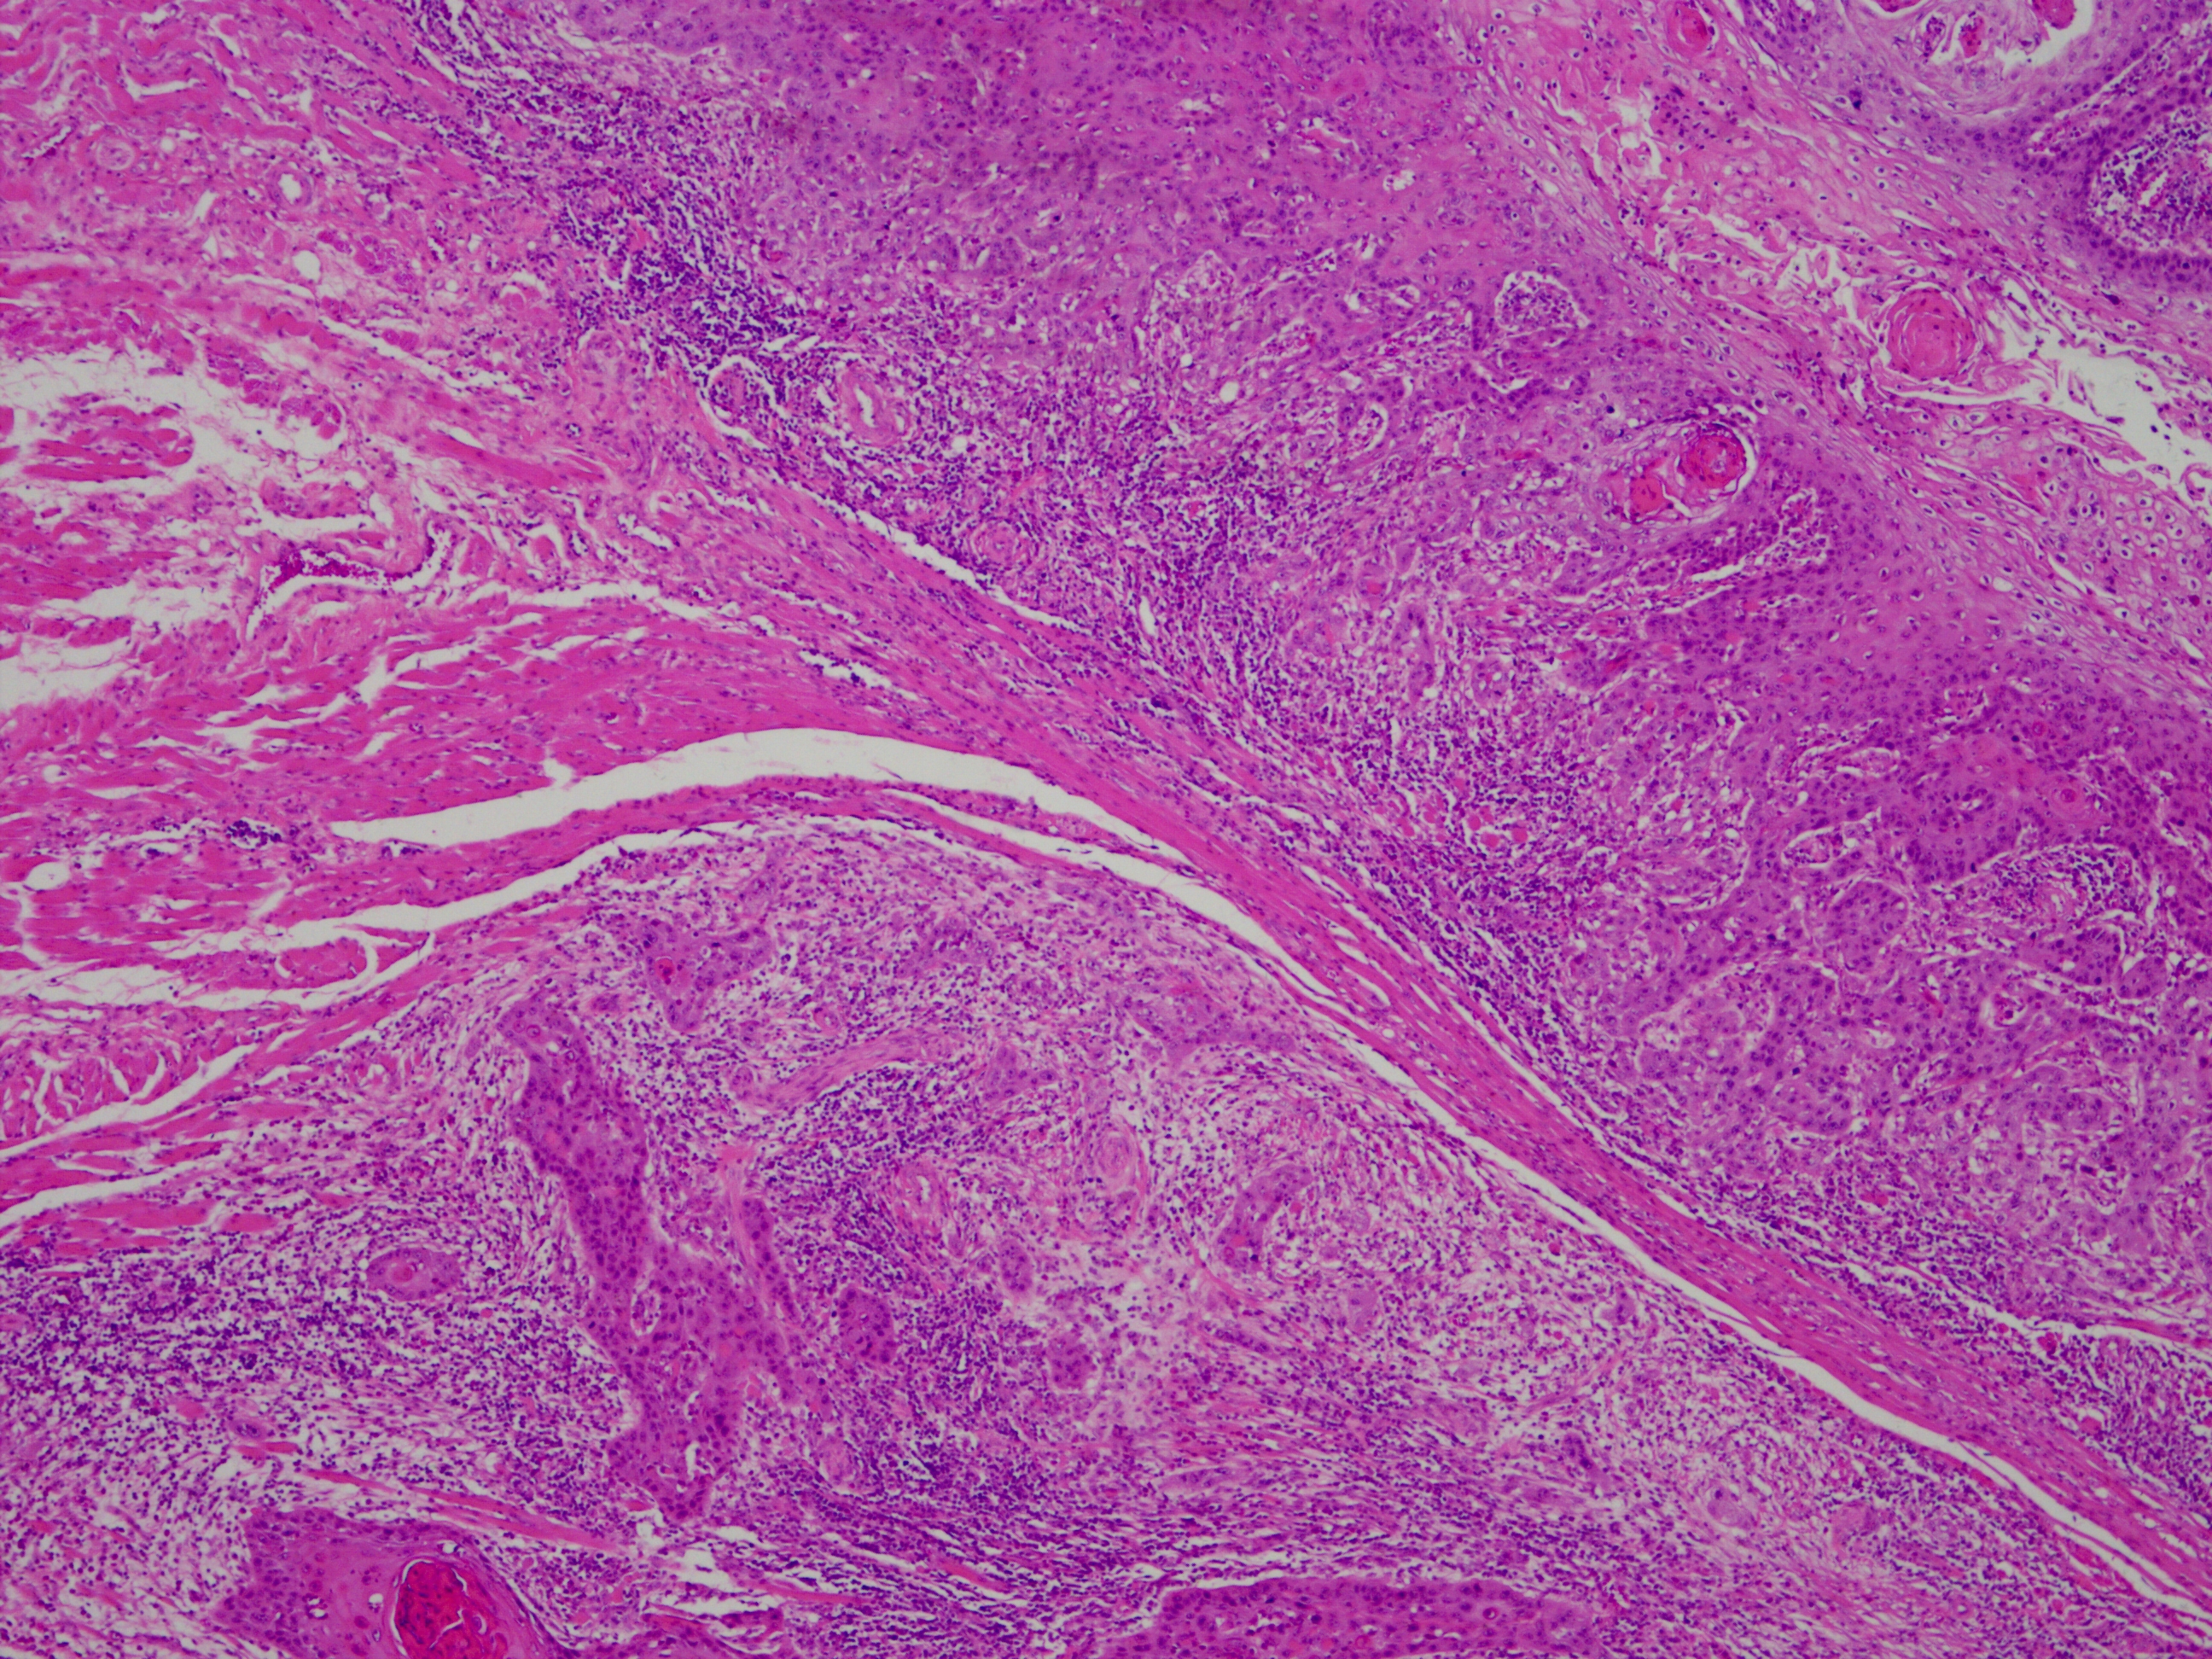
Figure 1. H&E, original magnification ×40.
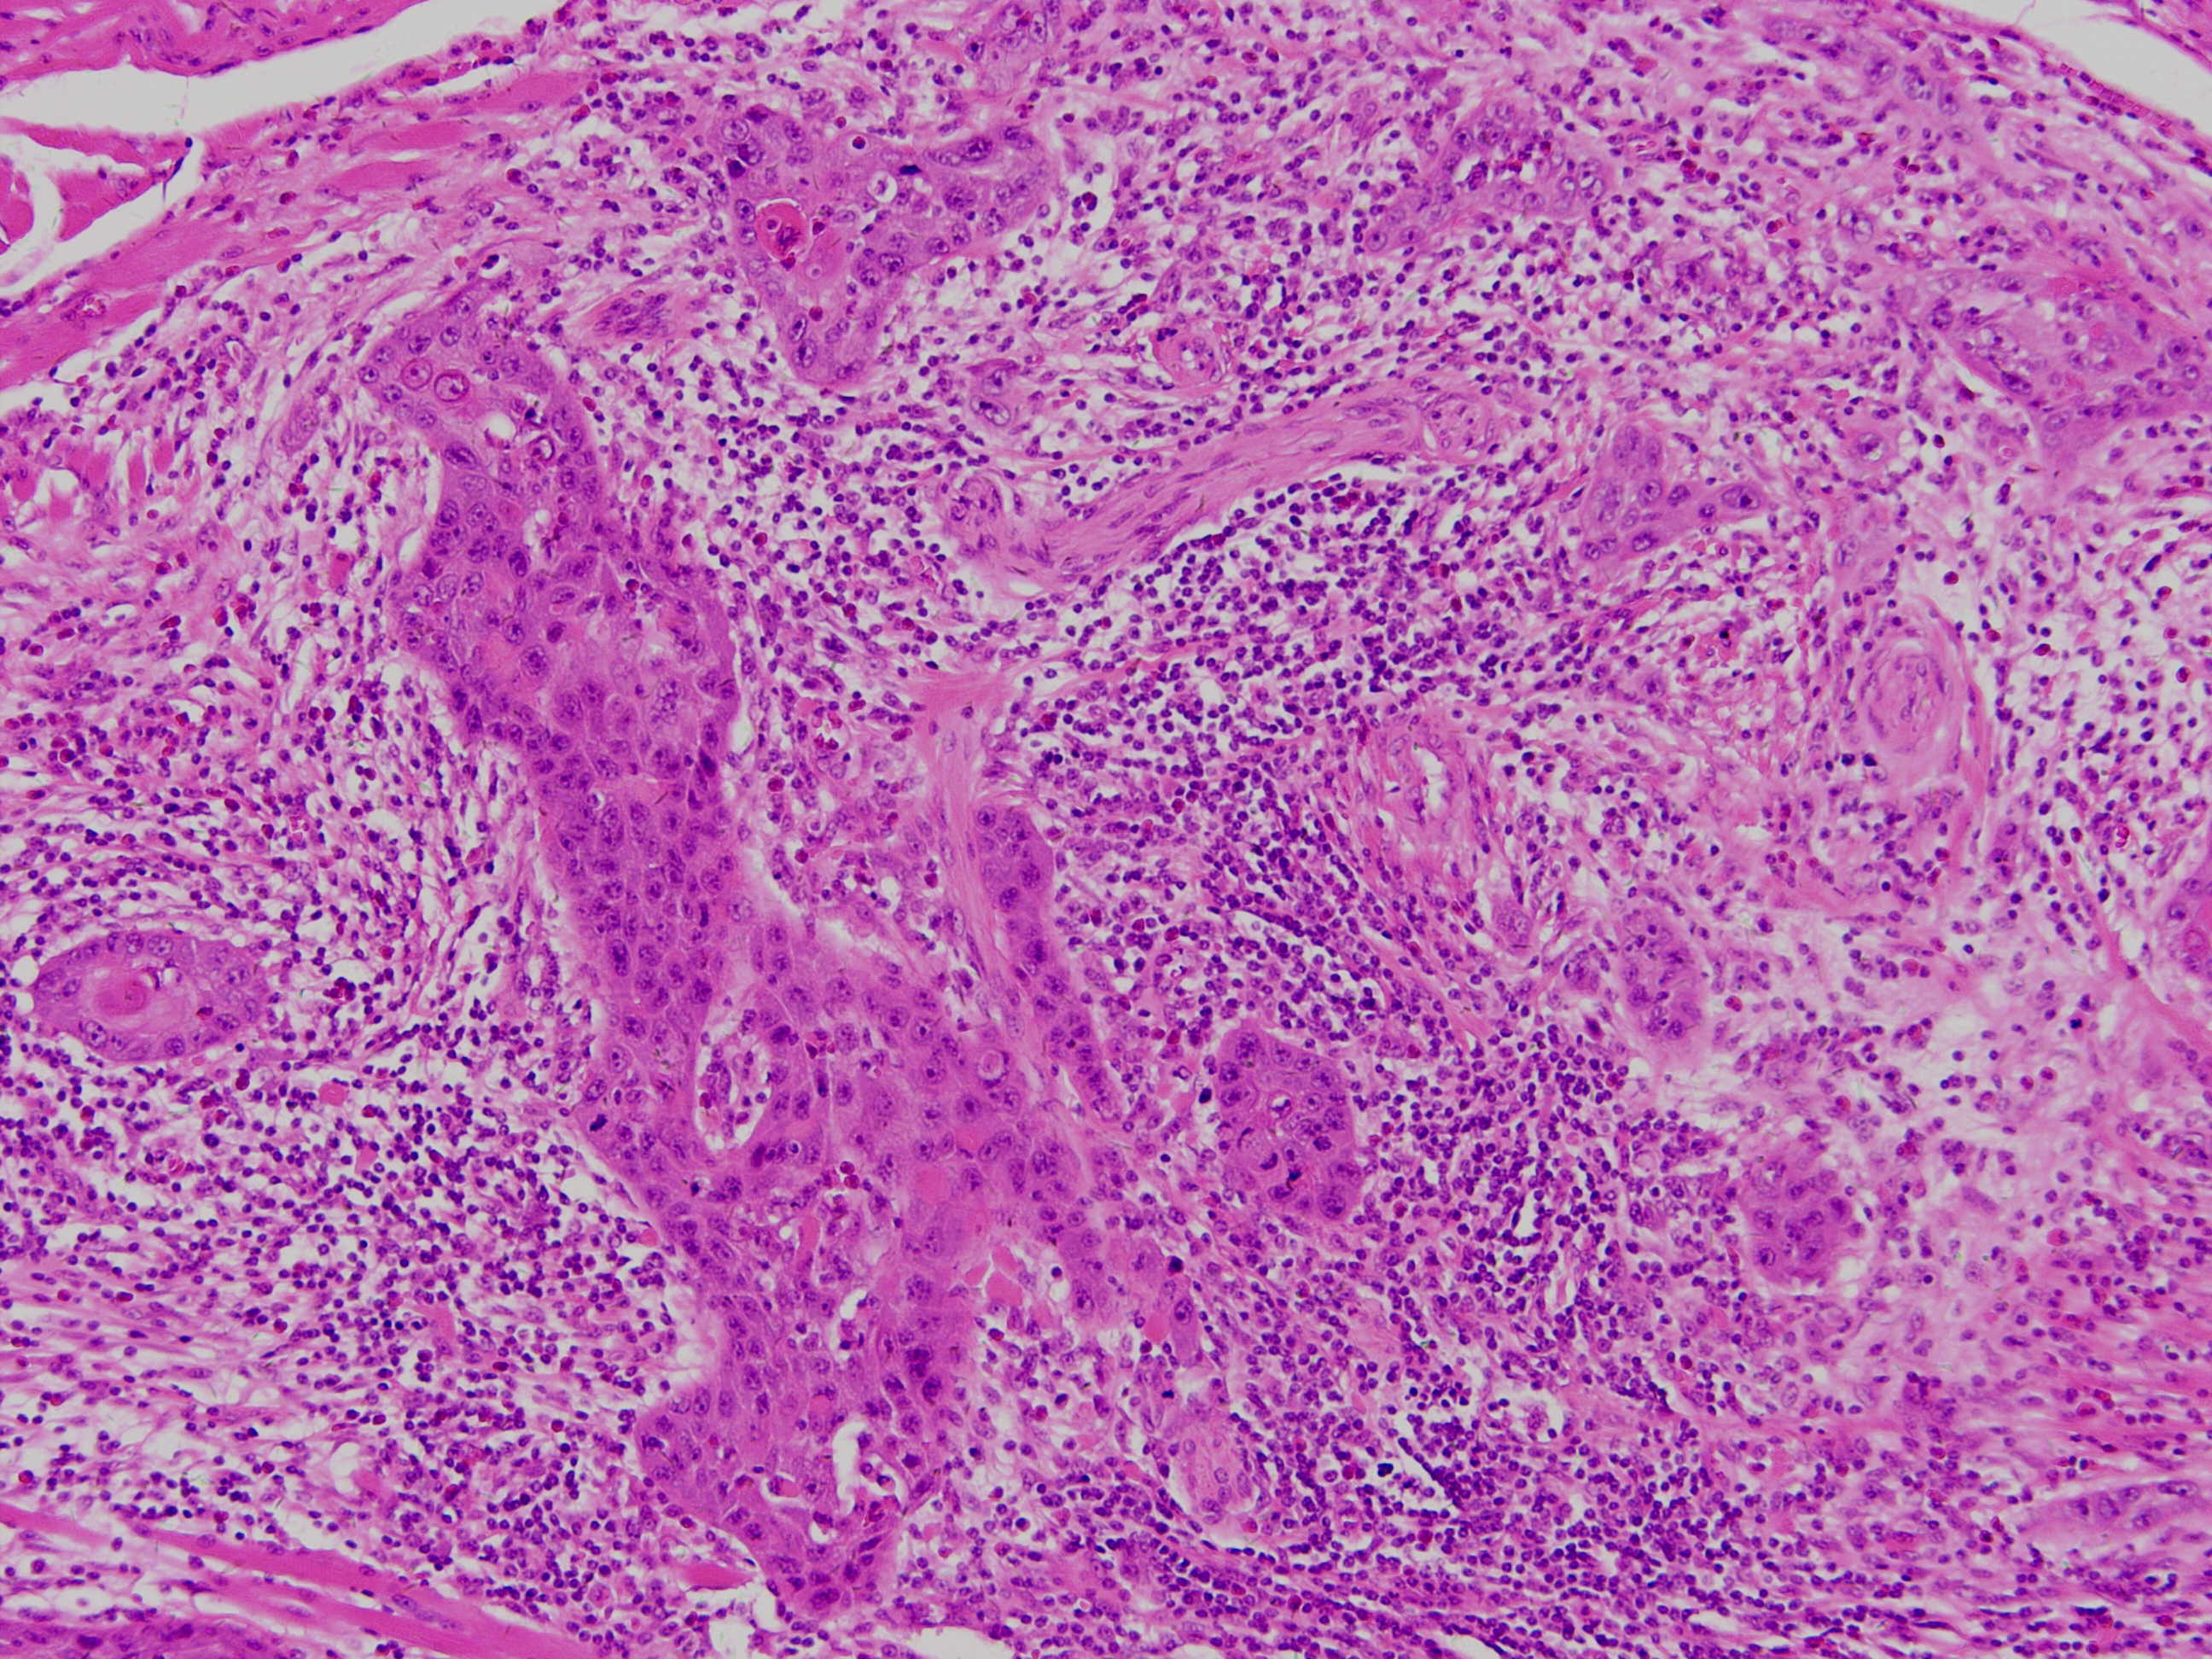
Figure 2. H&E, original magnification ×100.
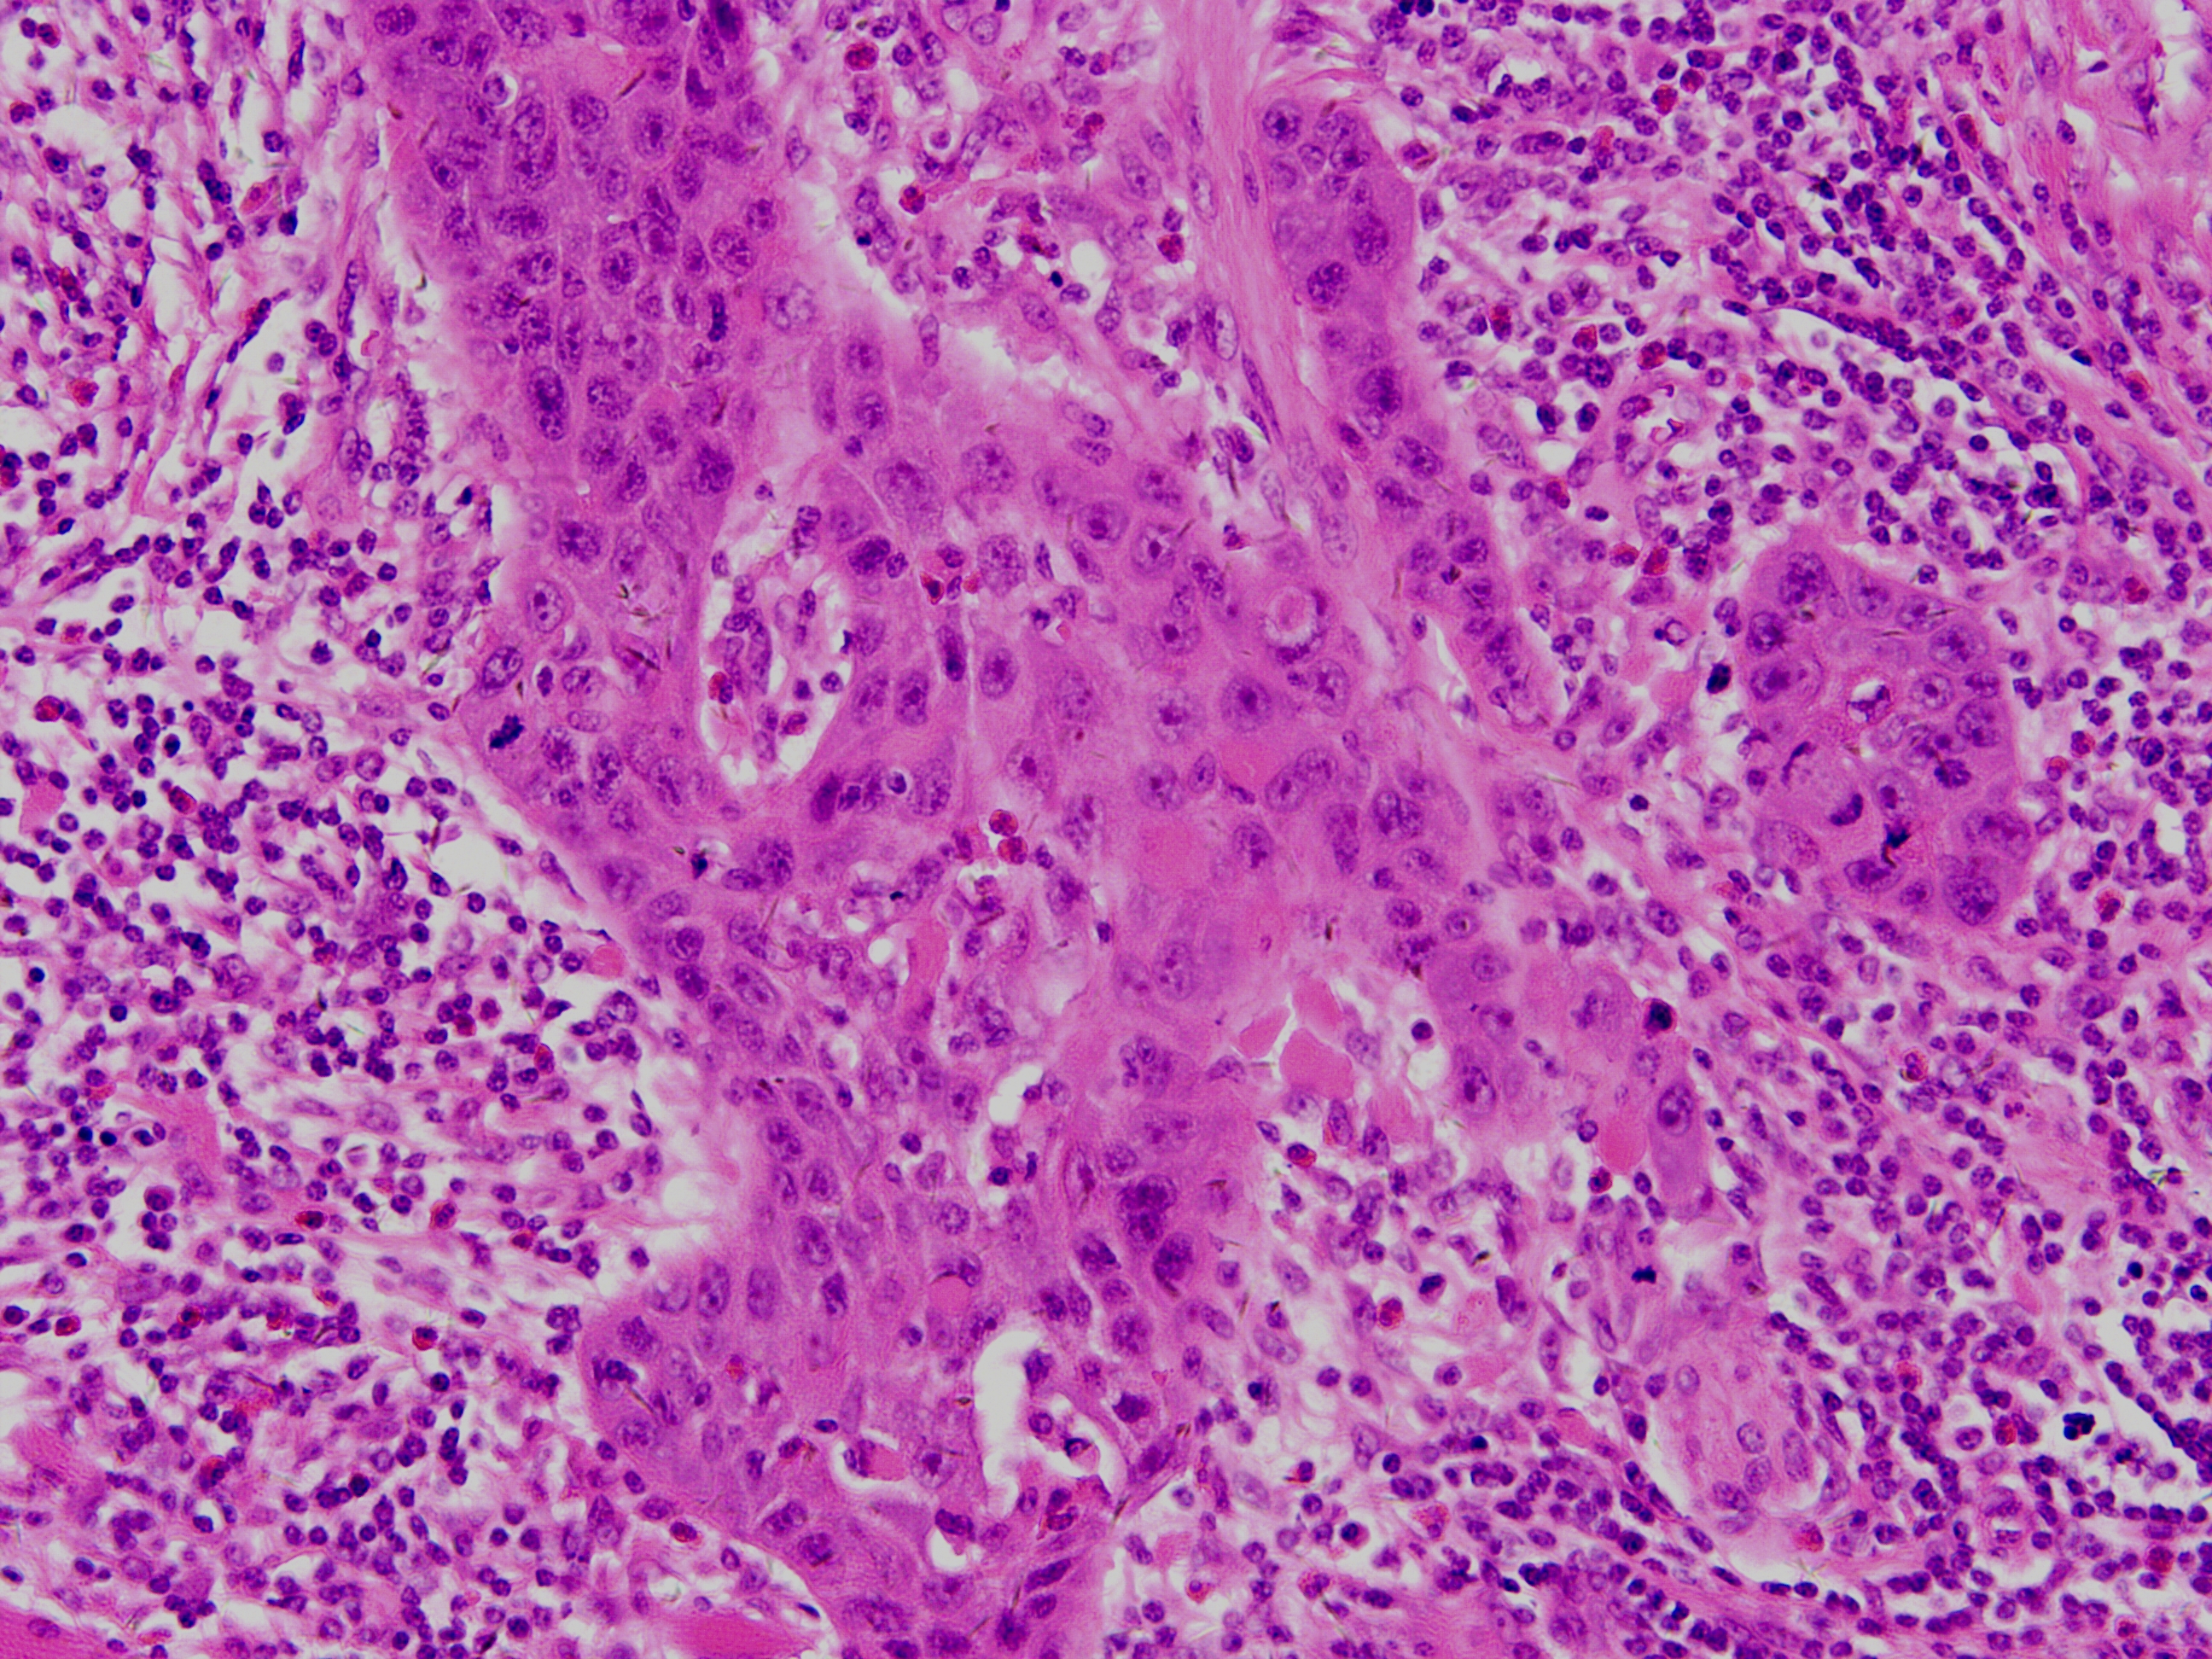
Figure 3. H&E, original magnification ×200.
Histology of a lesion of the tongue (H&E). The pathologist photographed the center of the lesion.
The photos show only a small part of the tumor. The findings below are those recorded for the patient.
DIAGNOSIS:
Oral squamous cell carcinoma, poorly differentiated.
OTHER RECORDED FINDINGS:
The record shows no perineural invasion, vascular invasion or regional lymph node metastasis. The record gives the resection margin as negative.